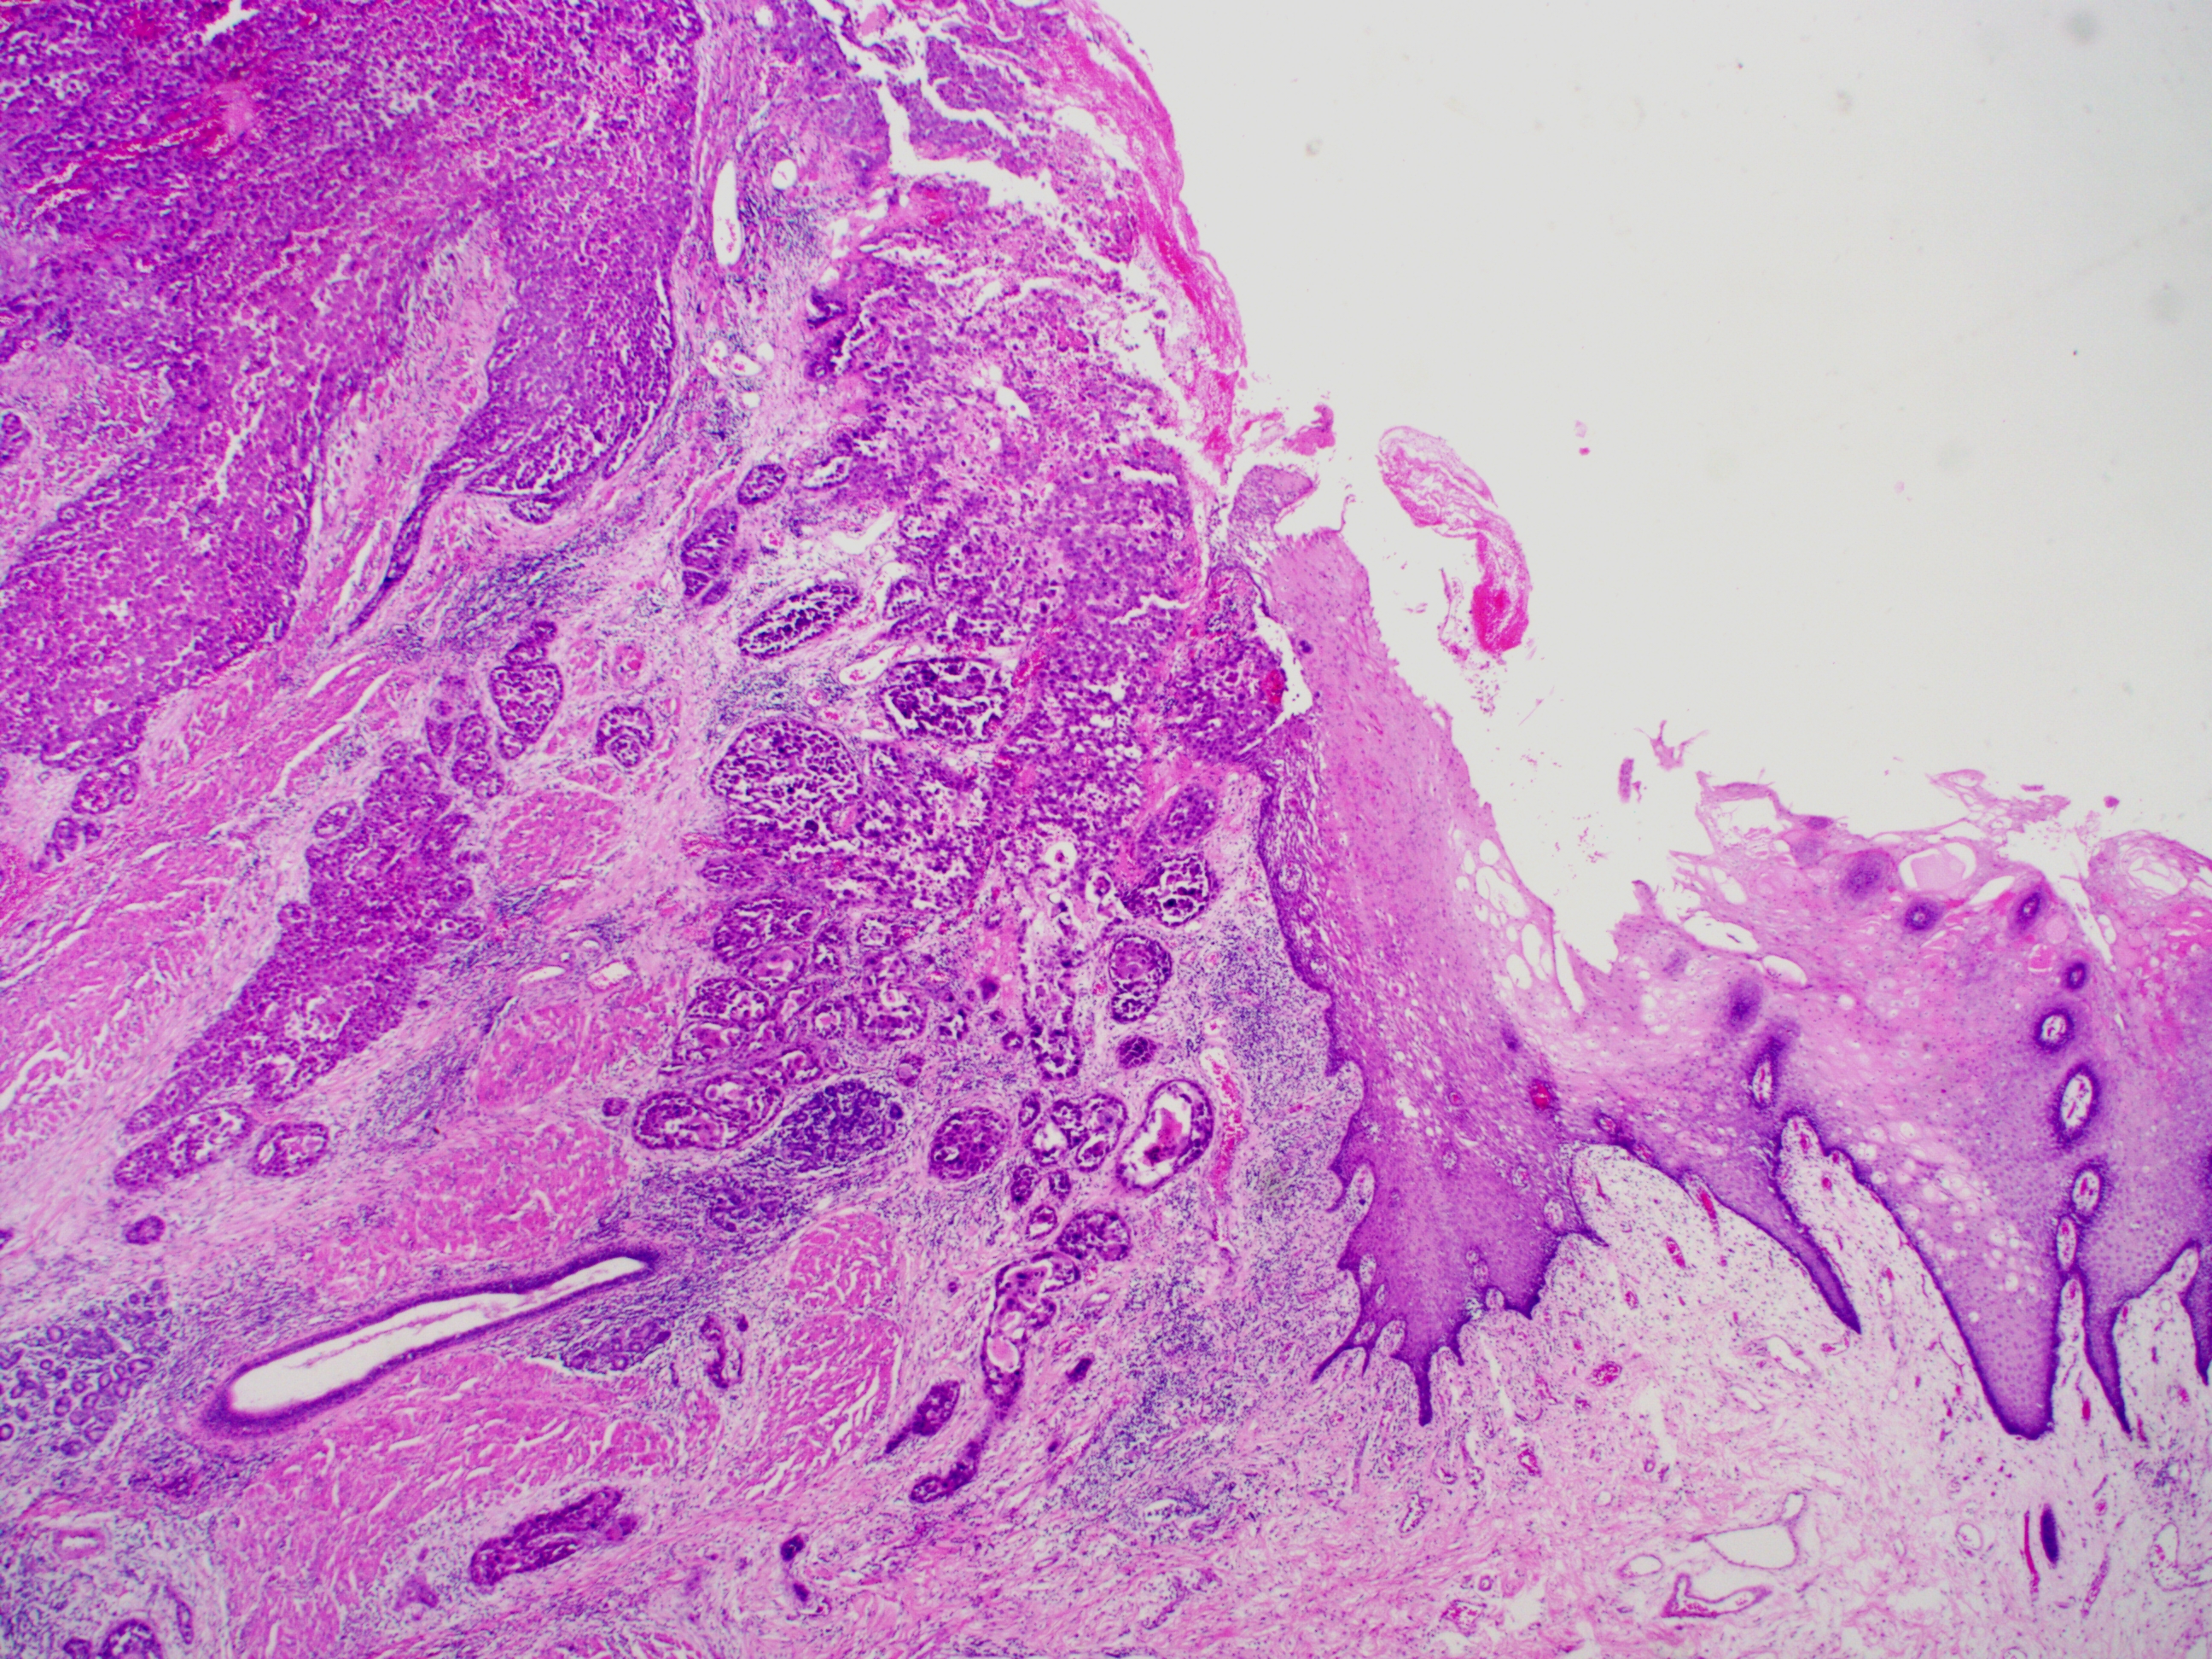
Above: 2x objective.
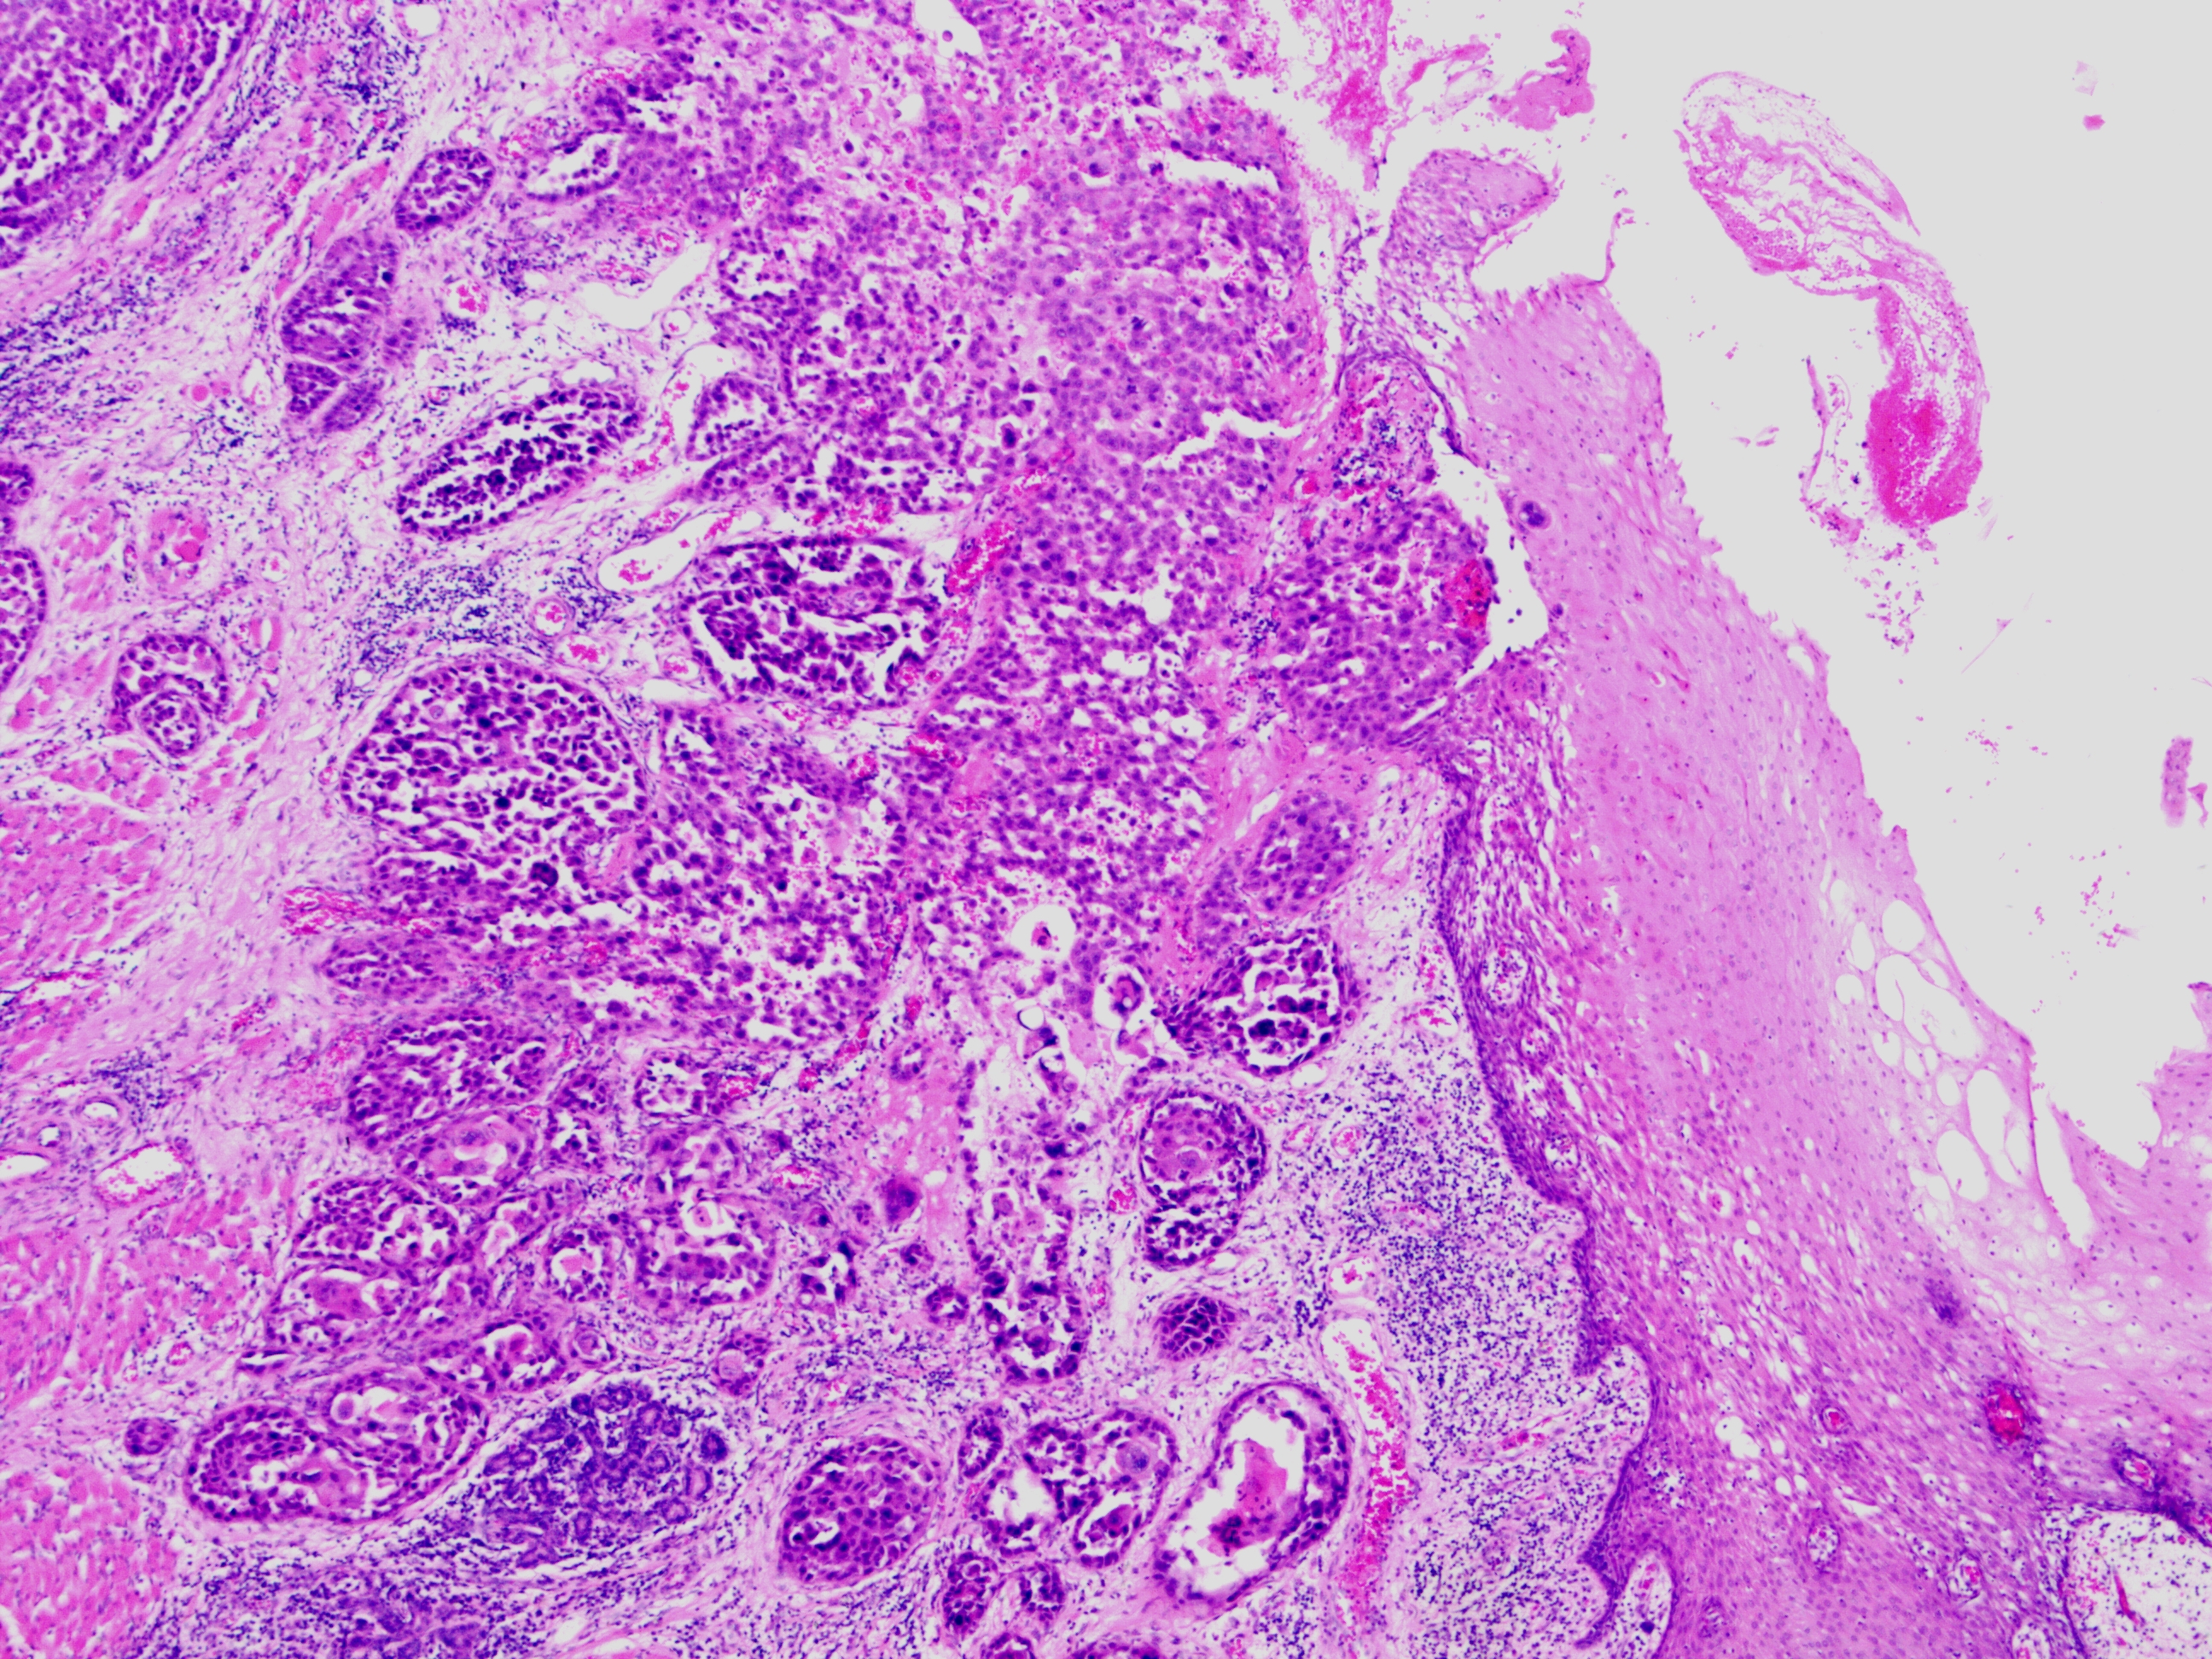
Above: 4x objective.
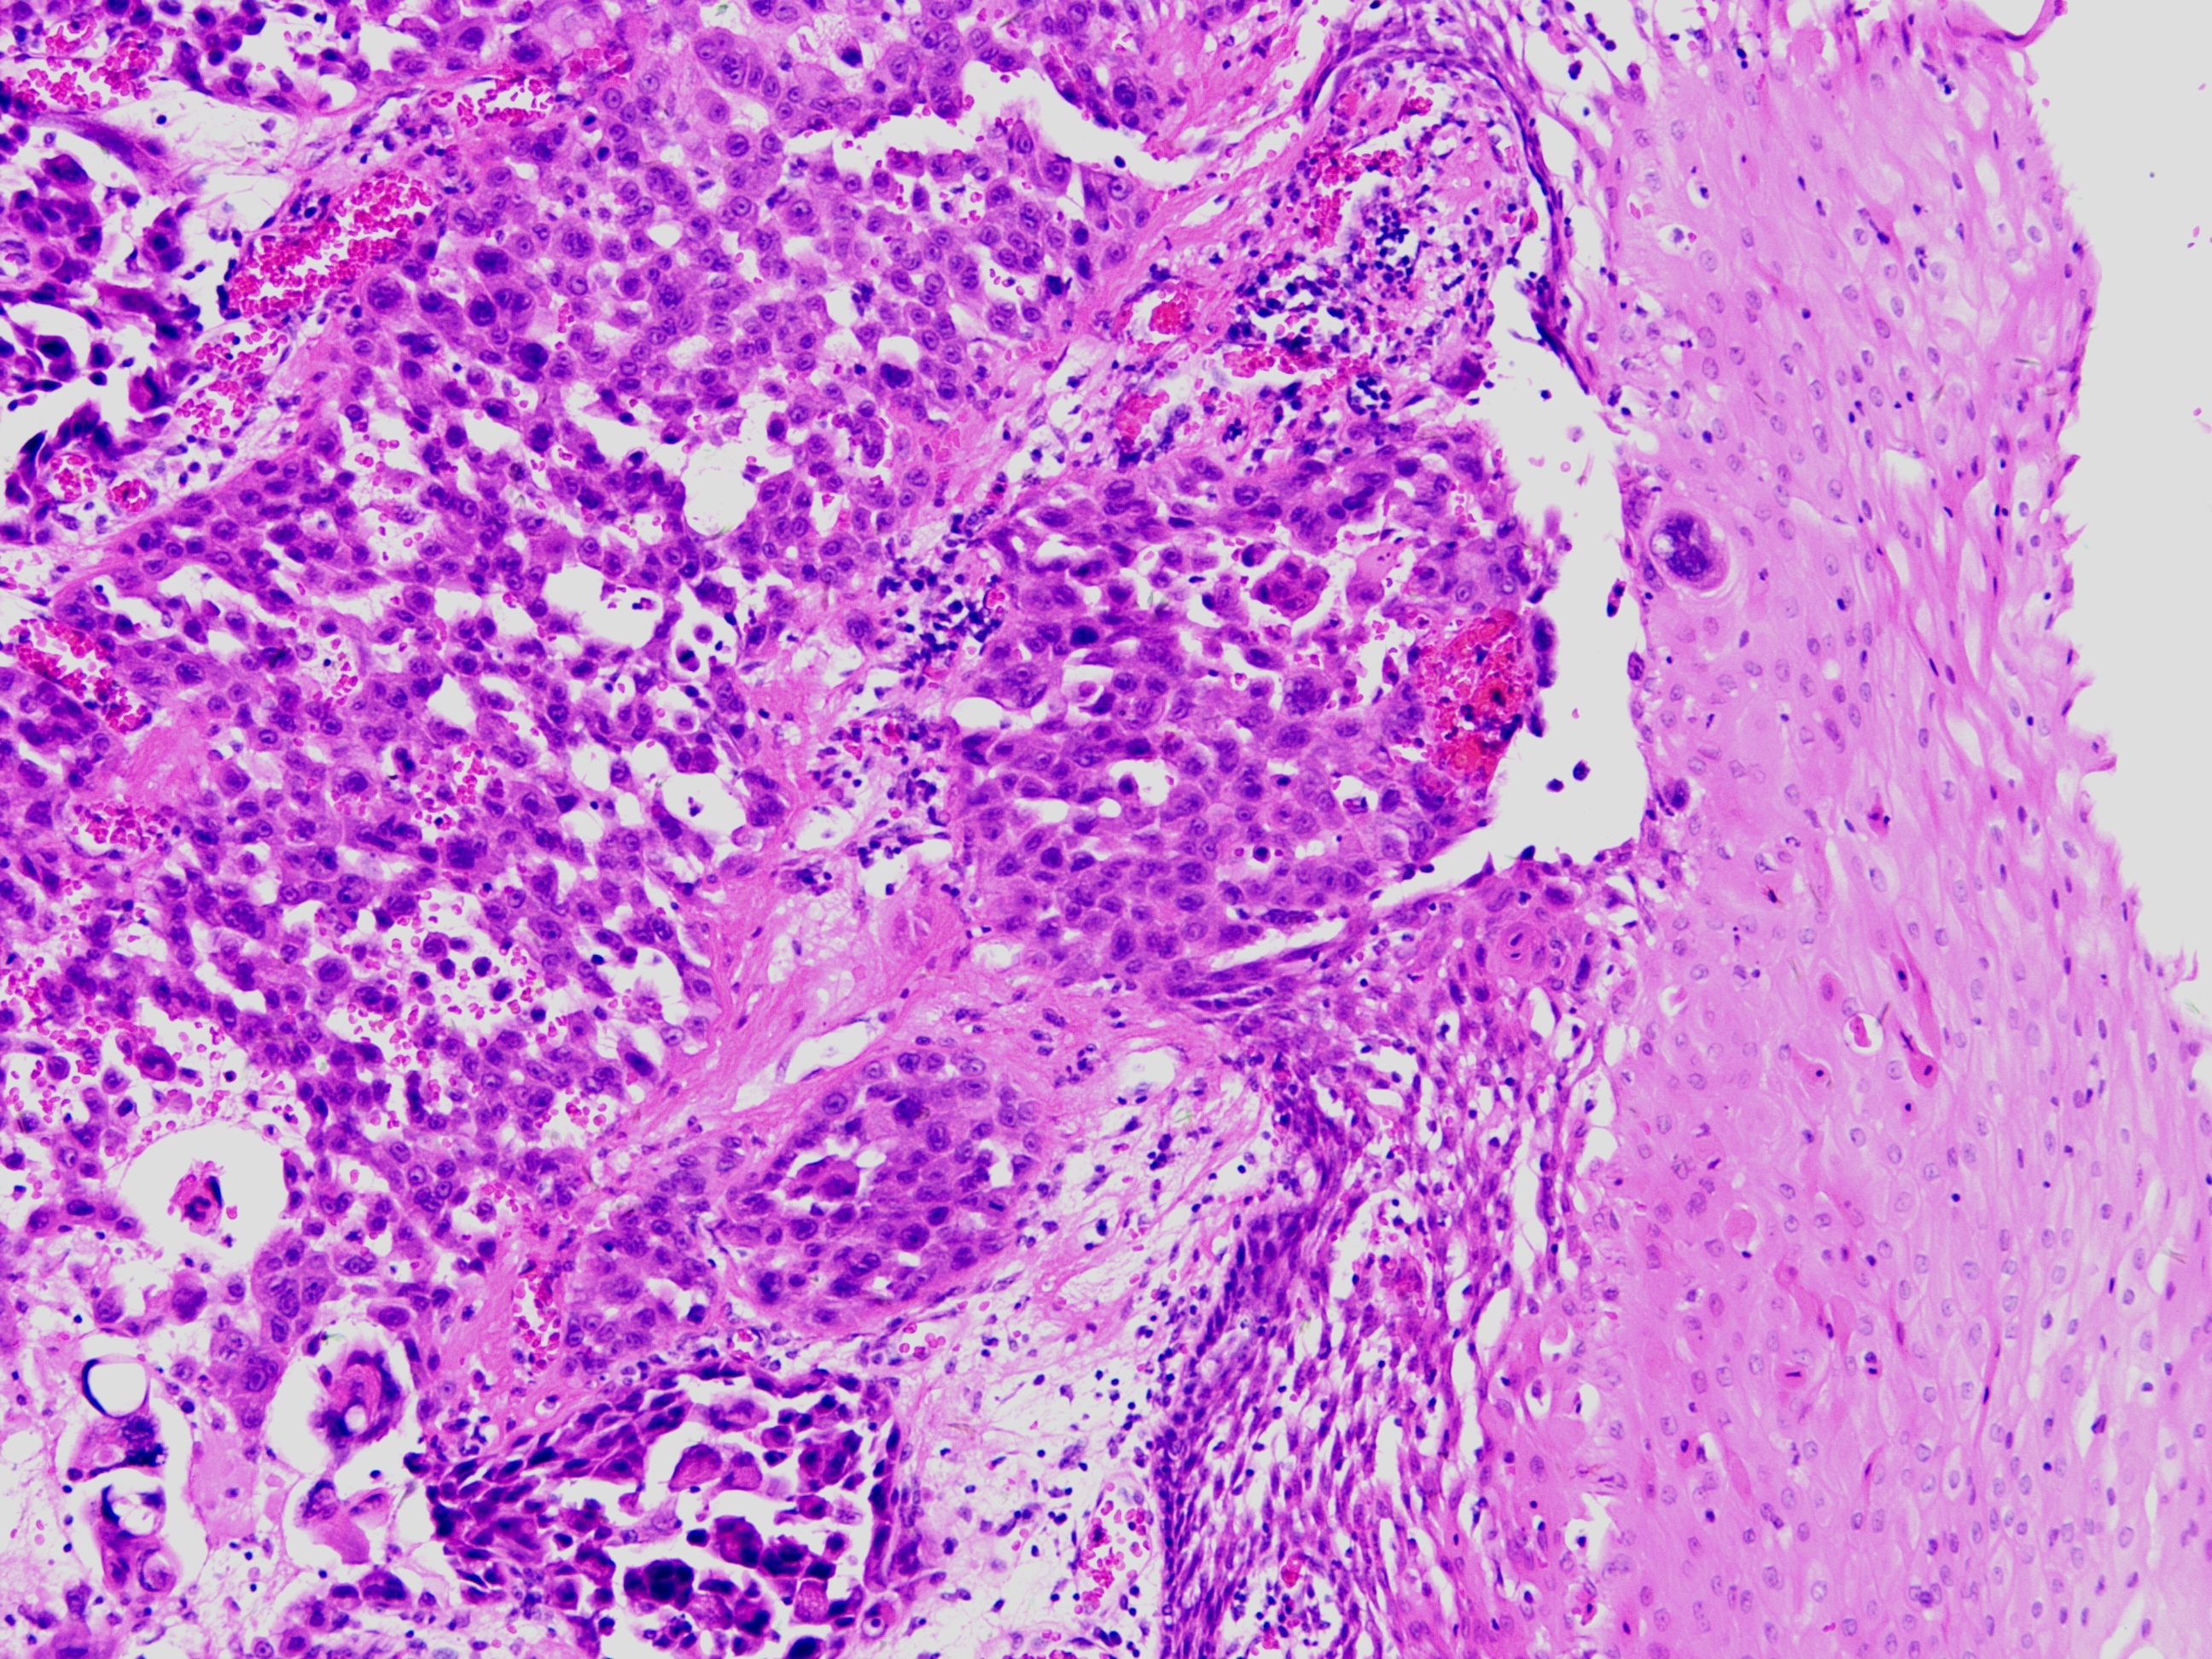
Above: 10x objective.
Light microscopy, hematoxylin and eosin stain, tissue from the gingiva or jaw. In view is the tumor.
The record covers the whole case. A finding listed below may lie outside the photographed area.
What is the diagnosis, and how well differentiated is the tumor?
Squamous cell carcinoma (SCC), poorly differentiated.
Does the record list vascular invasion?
No.
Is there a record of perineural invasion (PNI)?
No.
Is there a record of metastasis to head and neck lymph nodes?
Yes.
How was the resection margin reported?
Clear of tumor.